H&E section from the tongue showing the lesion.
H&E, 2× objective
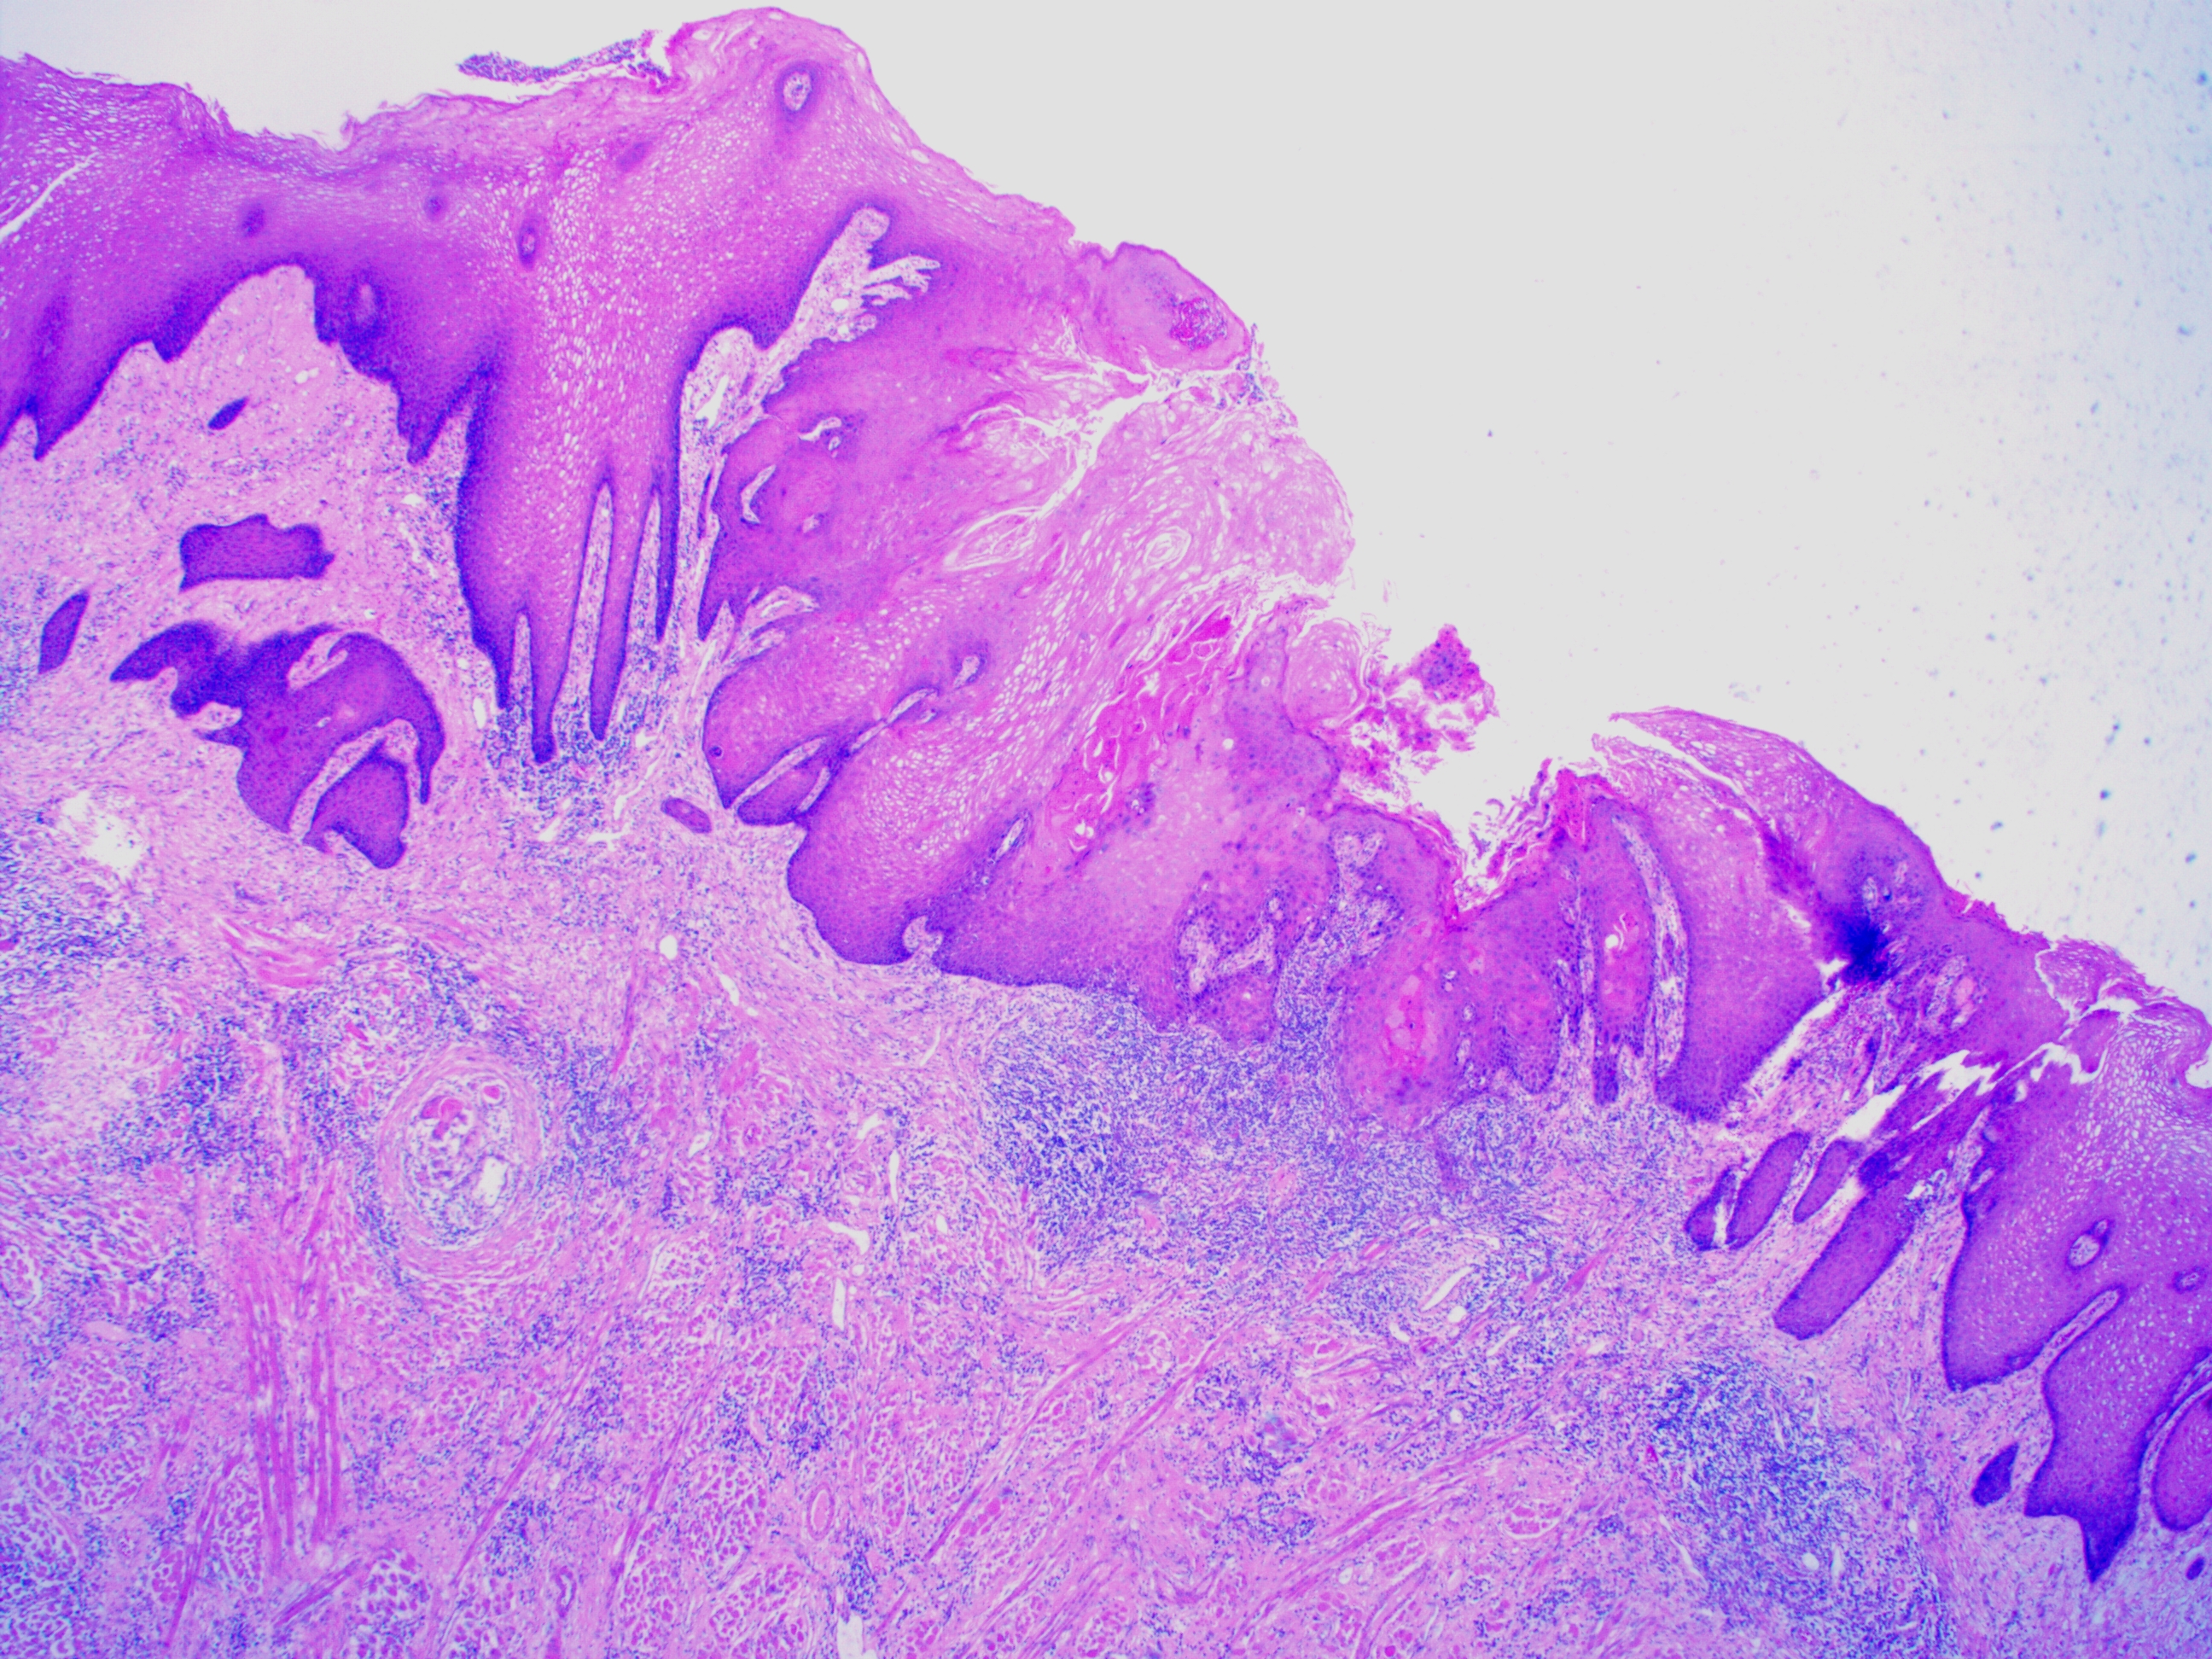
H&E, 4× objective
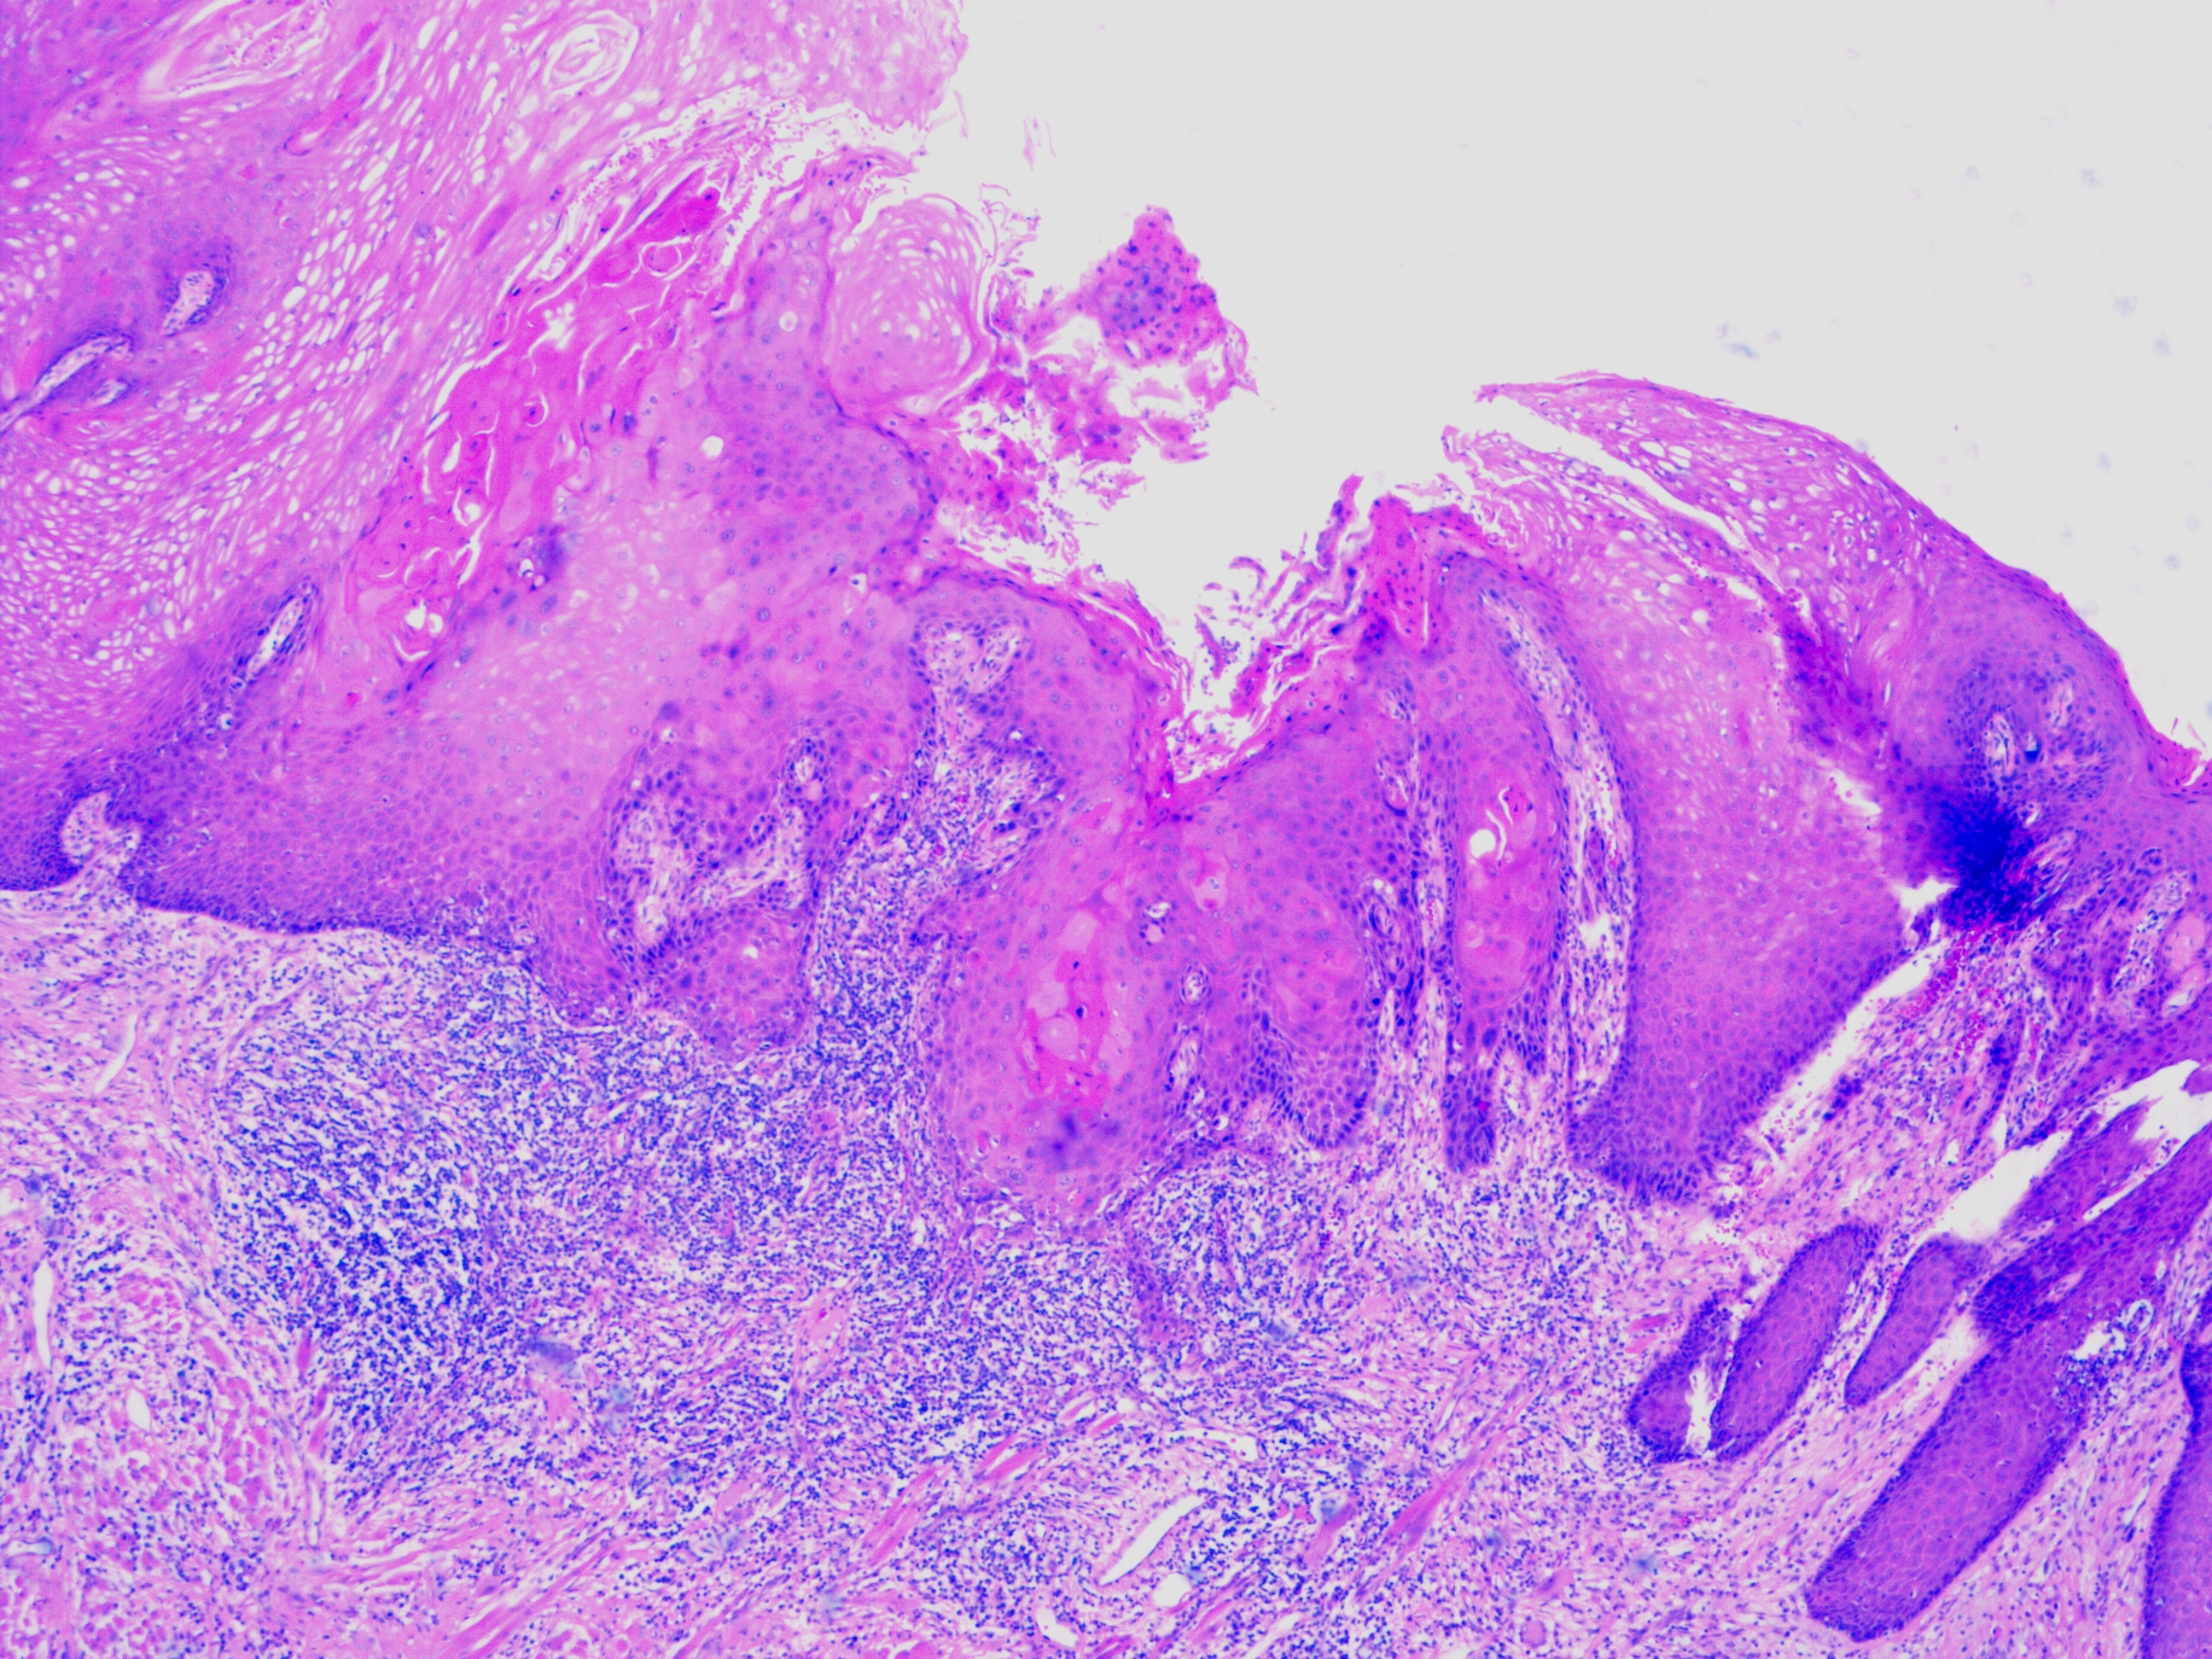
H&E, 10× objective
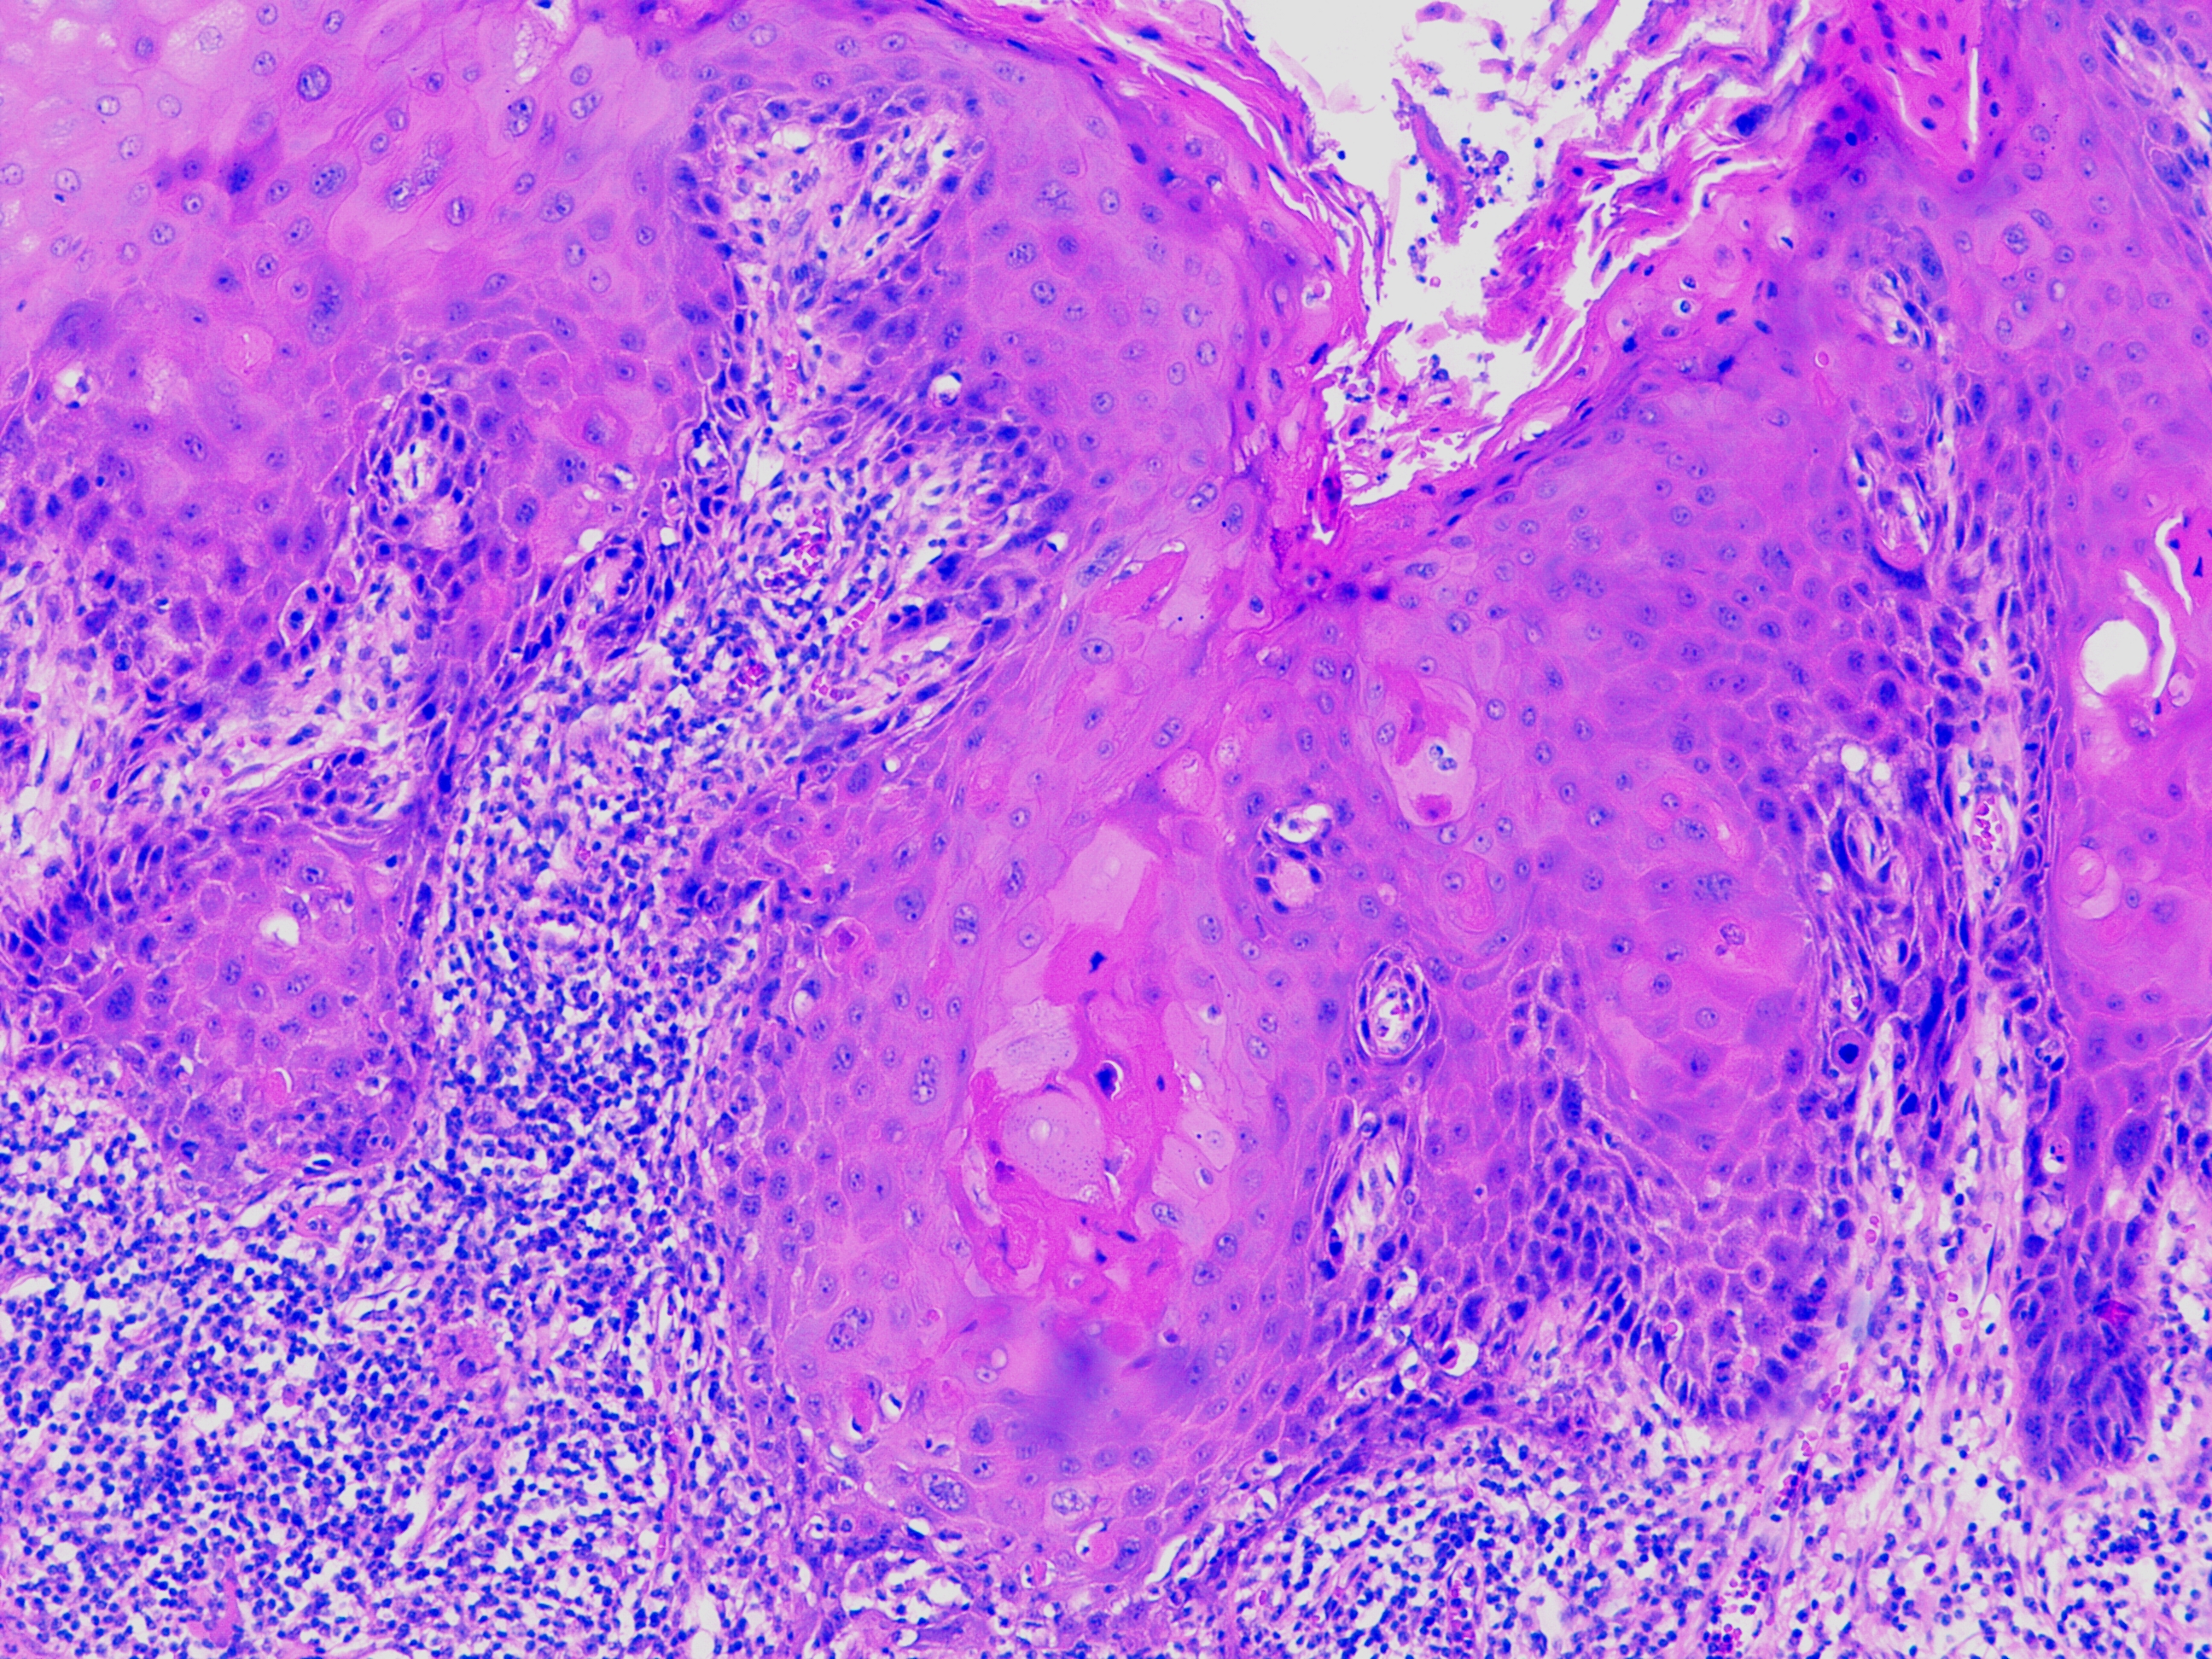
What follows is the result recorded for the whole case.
Diagnosis: oral squamous cell carcinoma
Differentiation: well differentiated